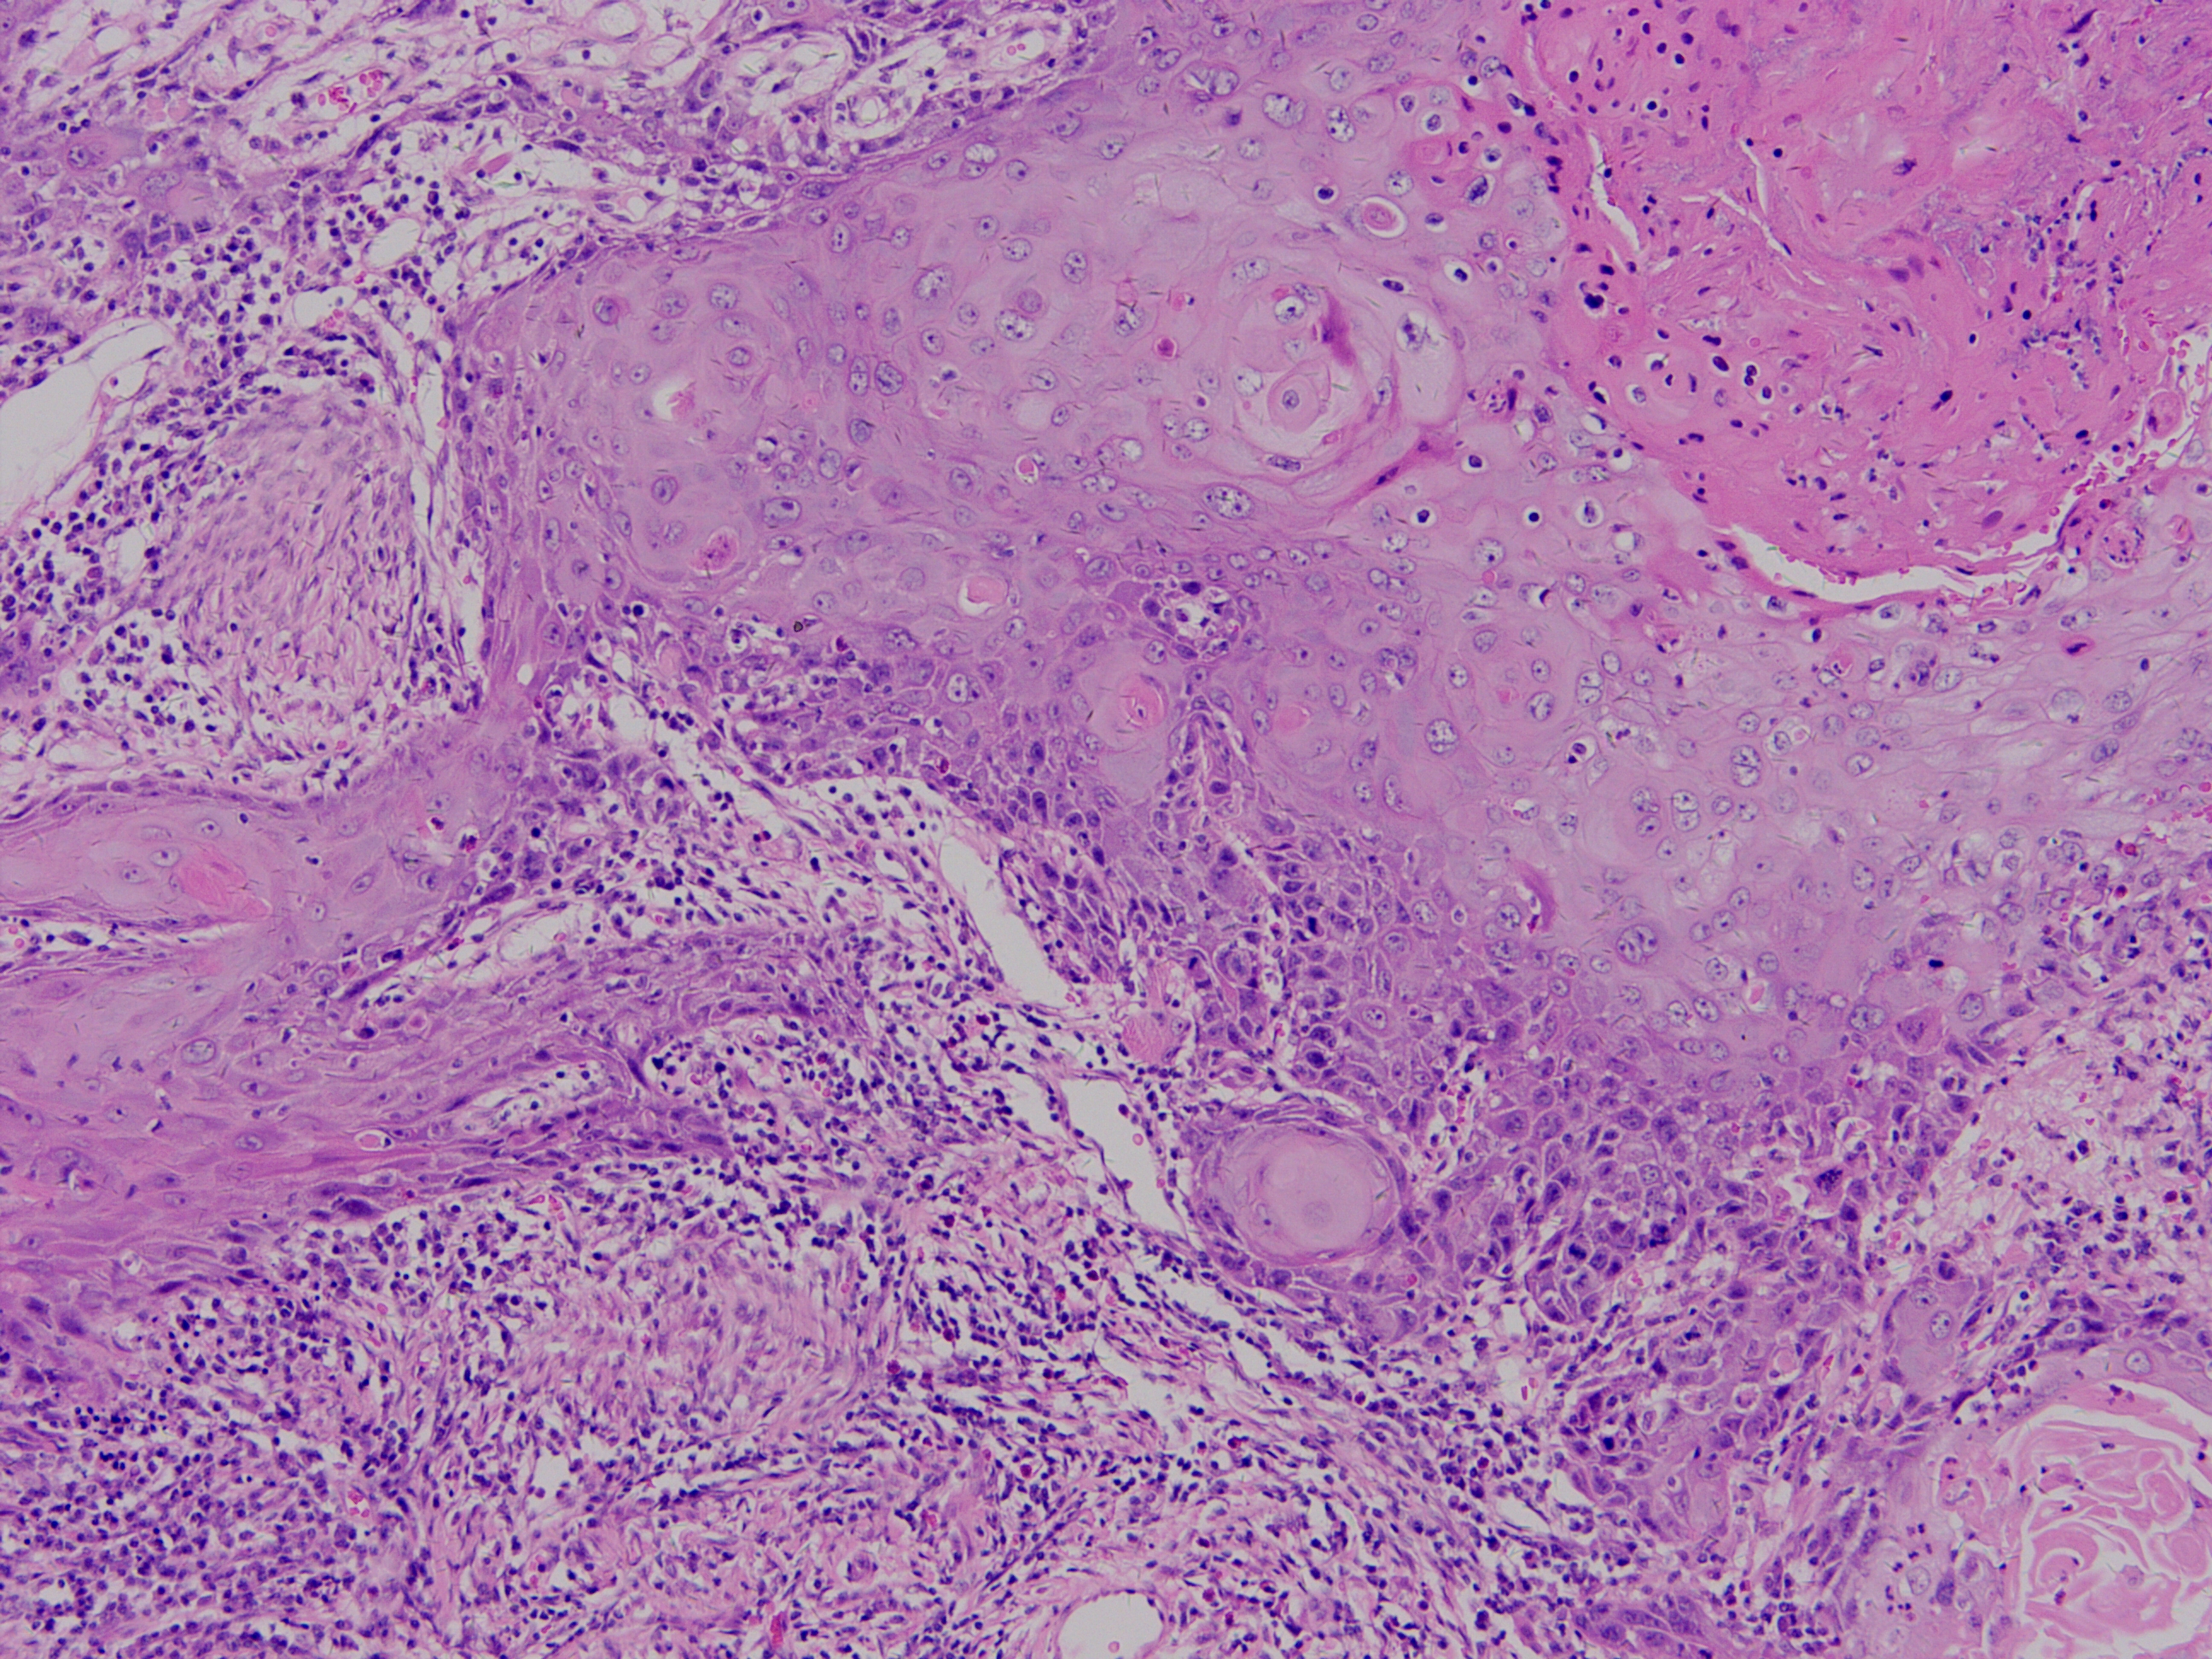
View 1: 10× objective.
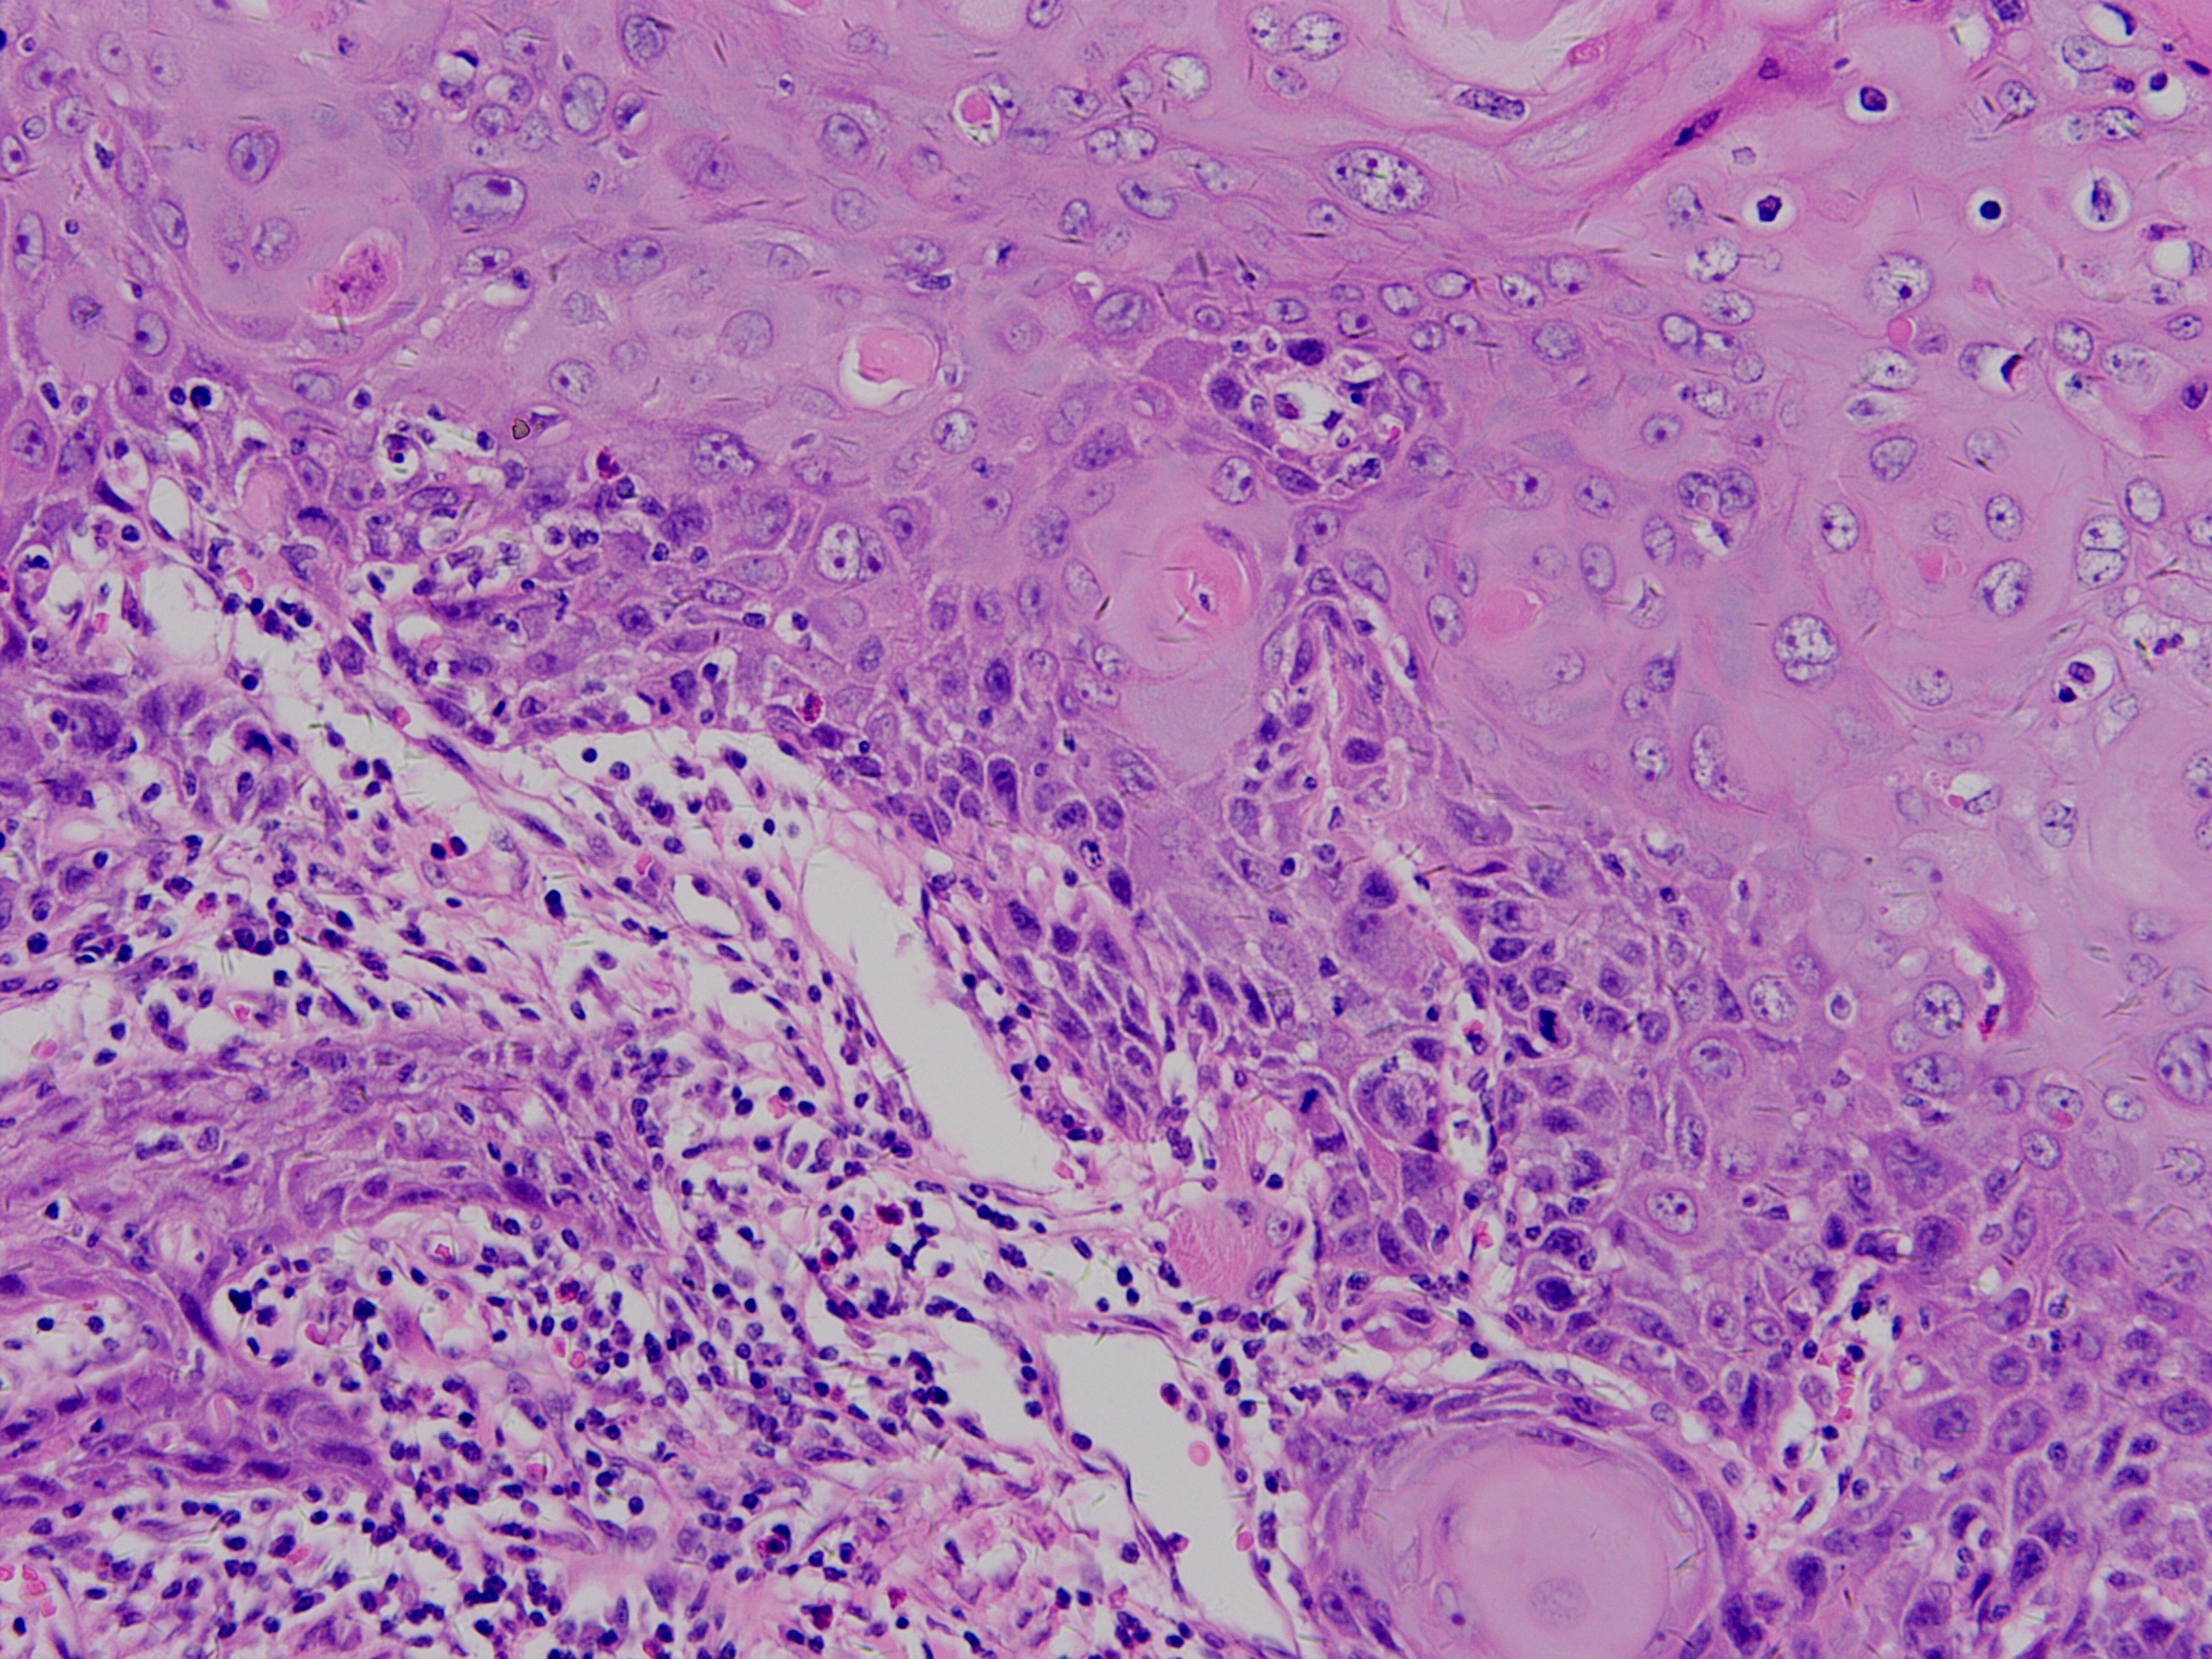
View 2: 20× objective.
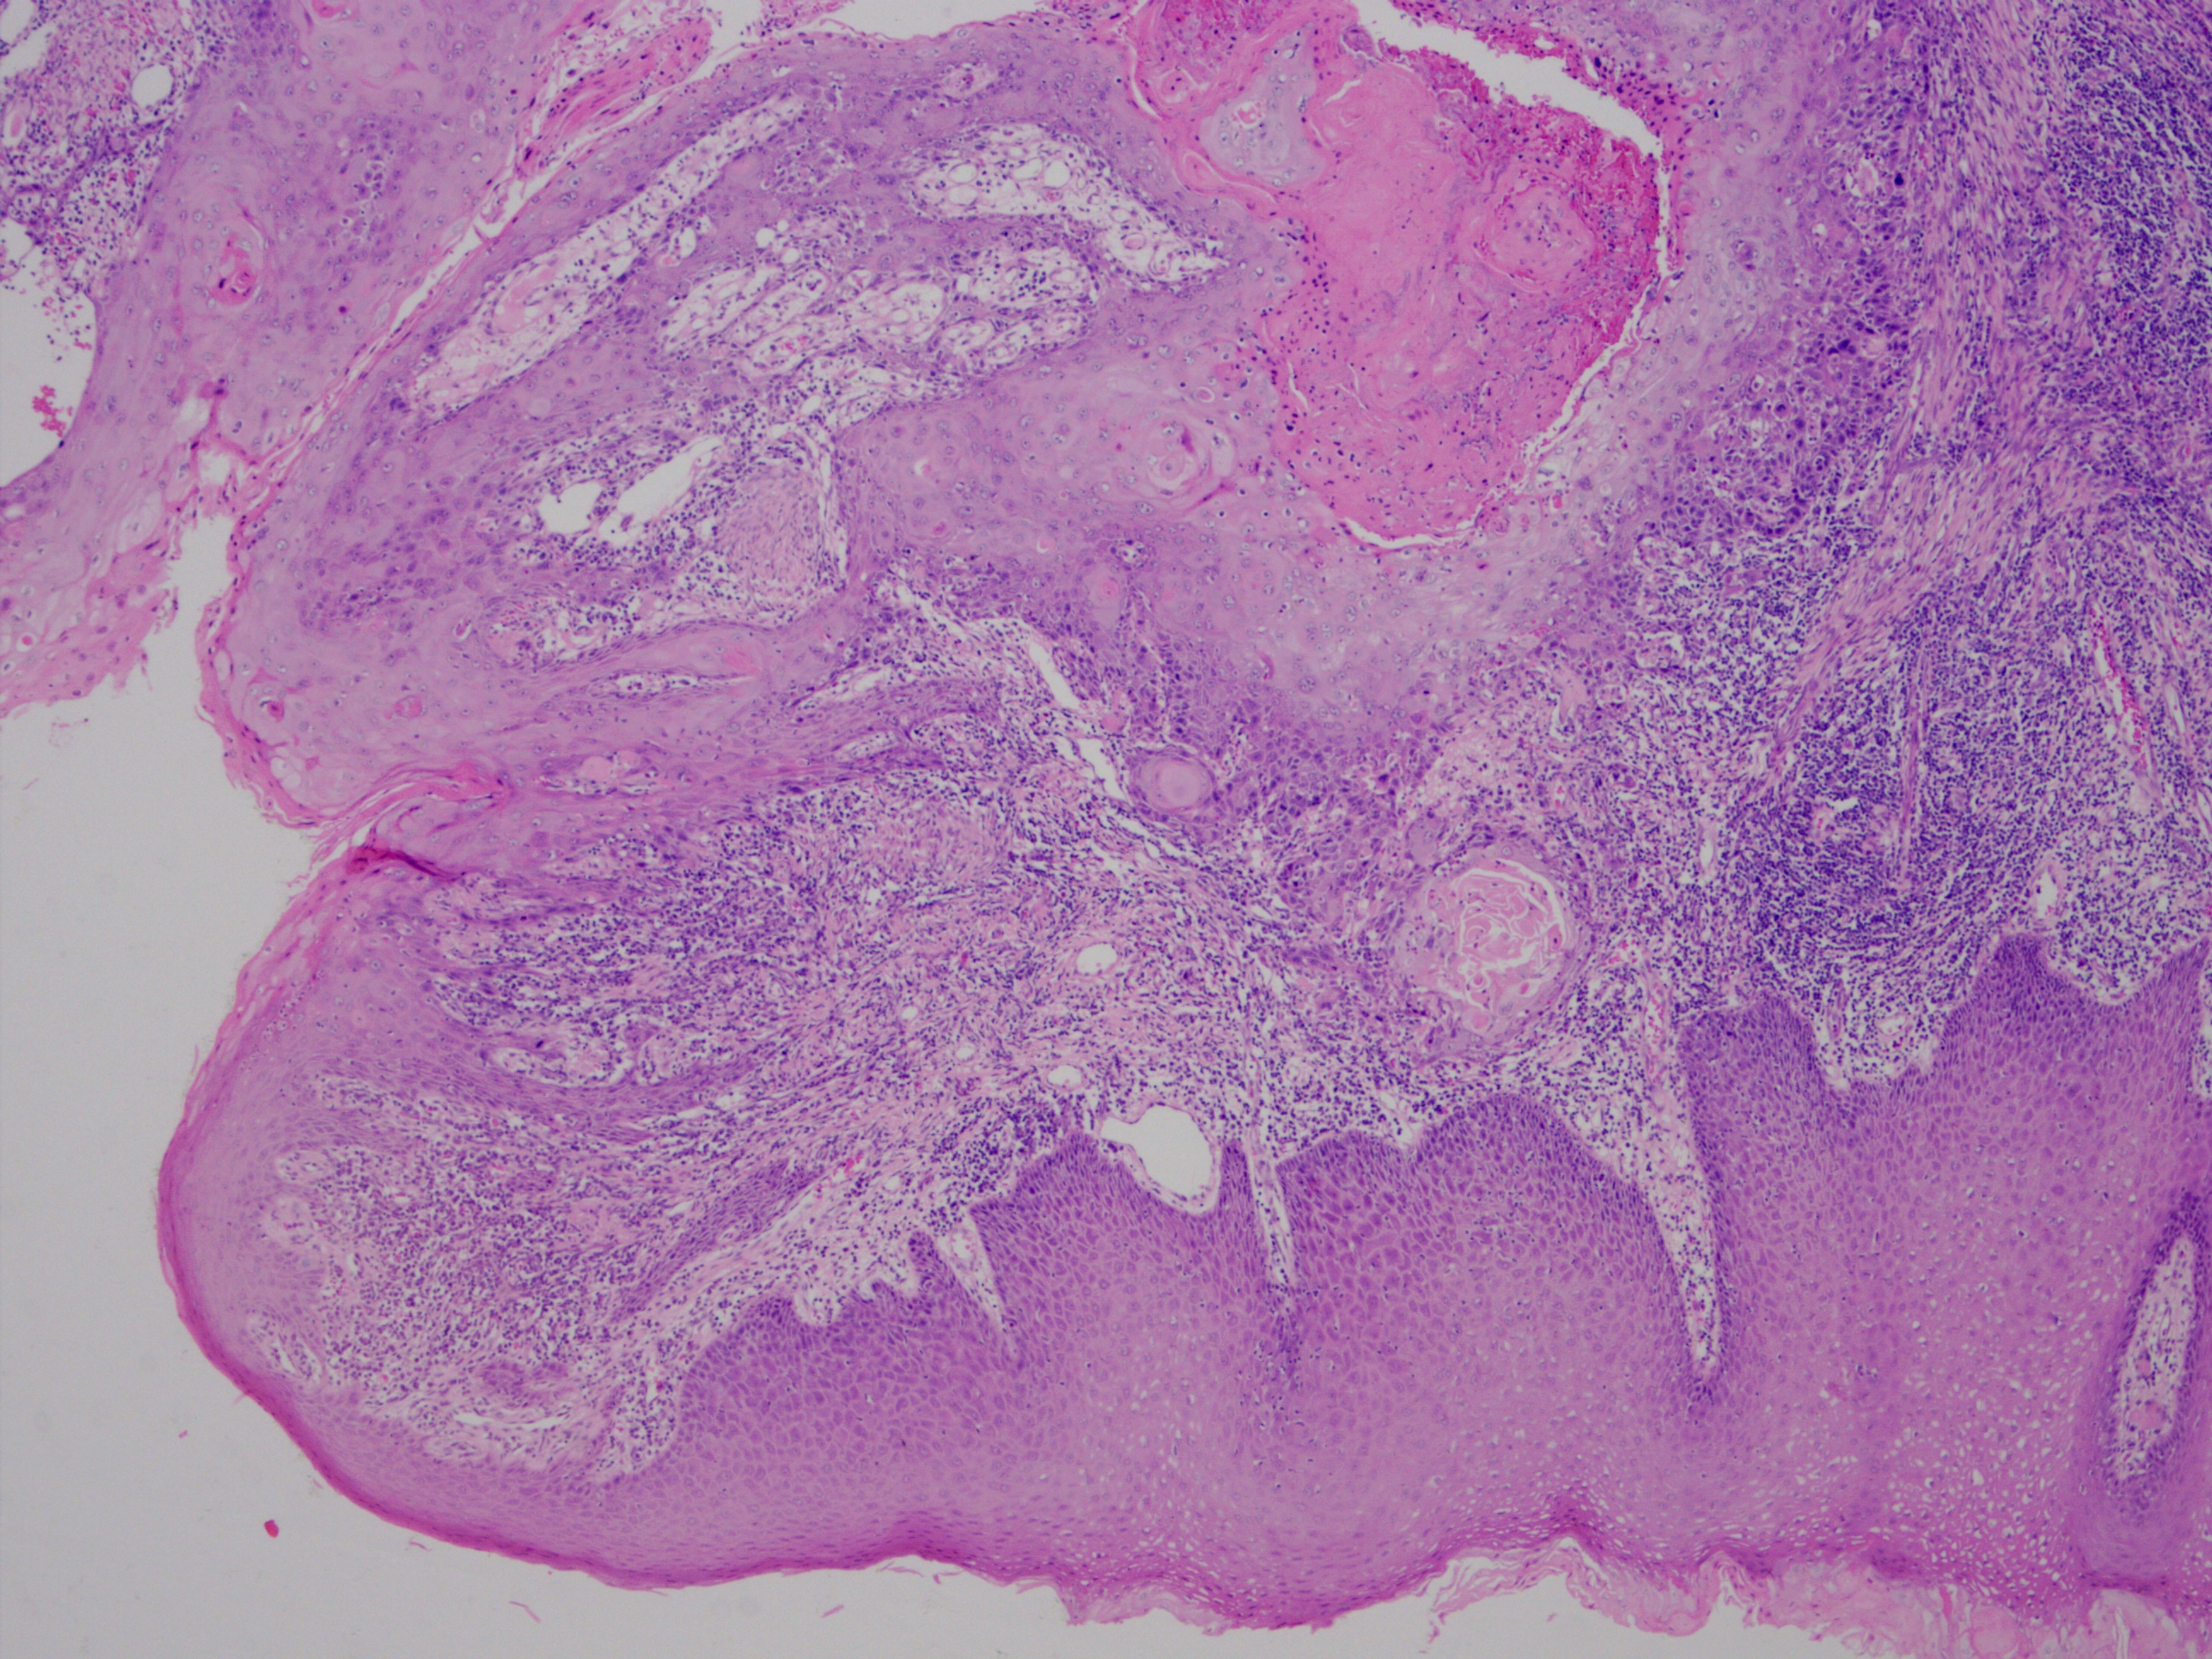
View 3: 4× objective.
H&E-stained tissue from a patient who had surgery for a lesion of the tongue. The photos show the tumor.
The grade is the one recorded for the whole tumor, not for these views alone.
{
  "diagnosis": "squamous cell carcinoma",
  "differentiation": "well differentiated"
}